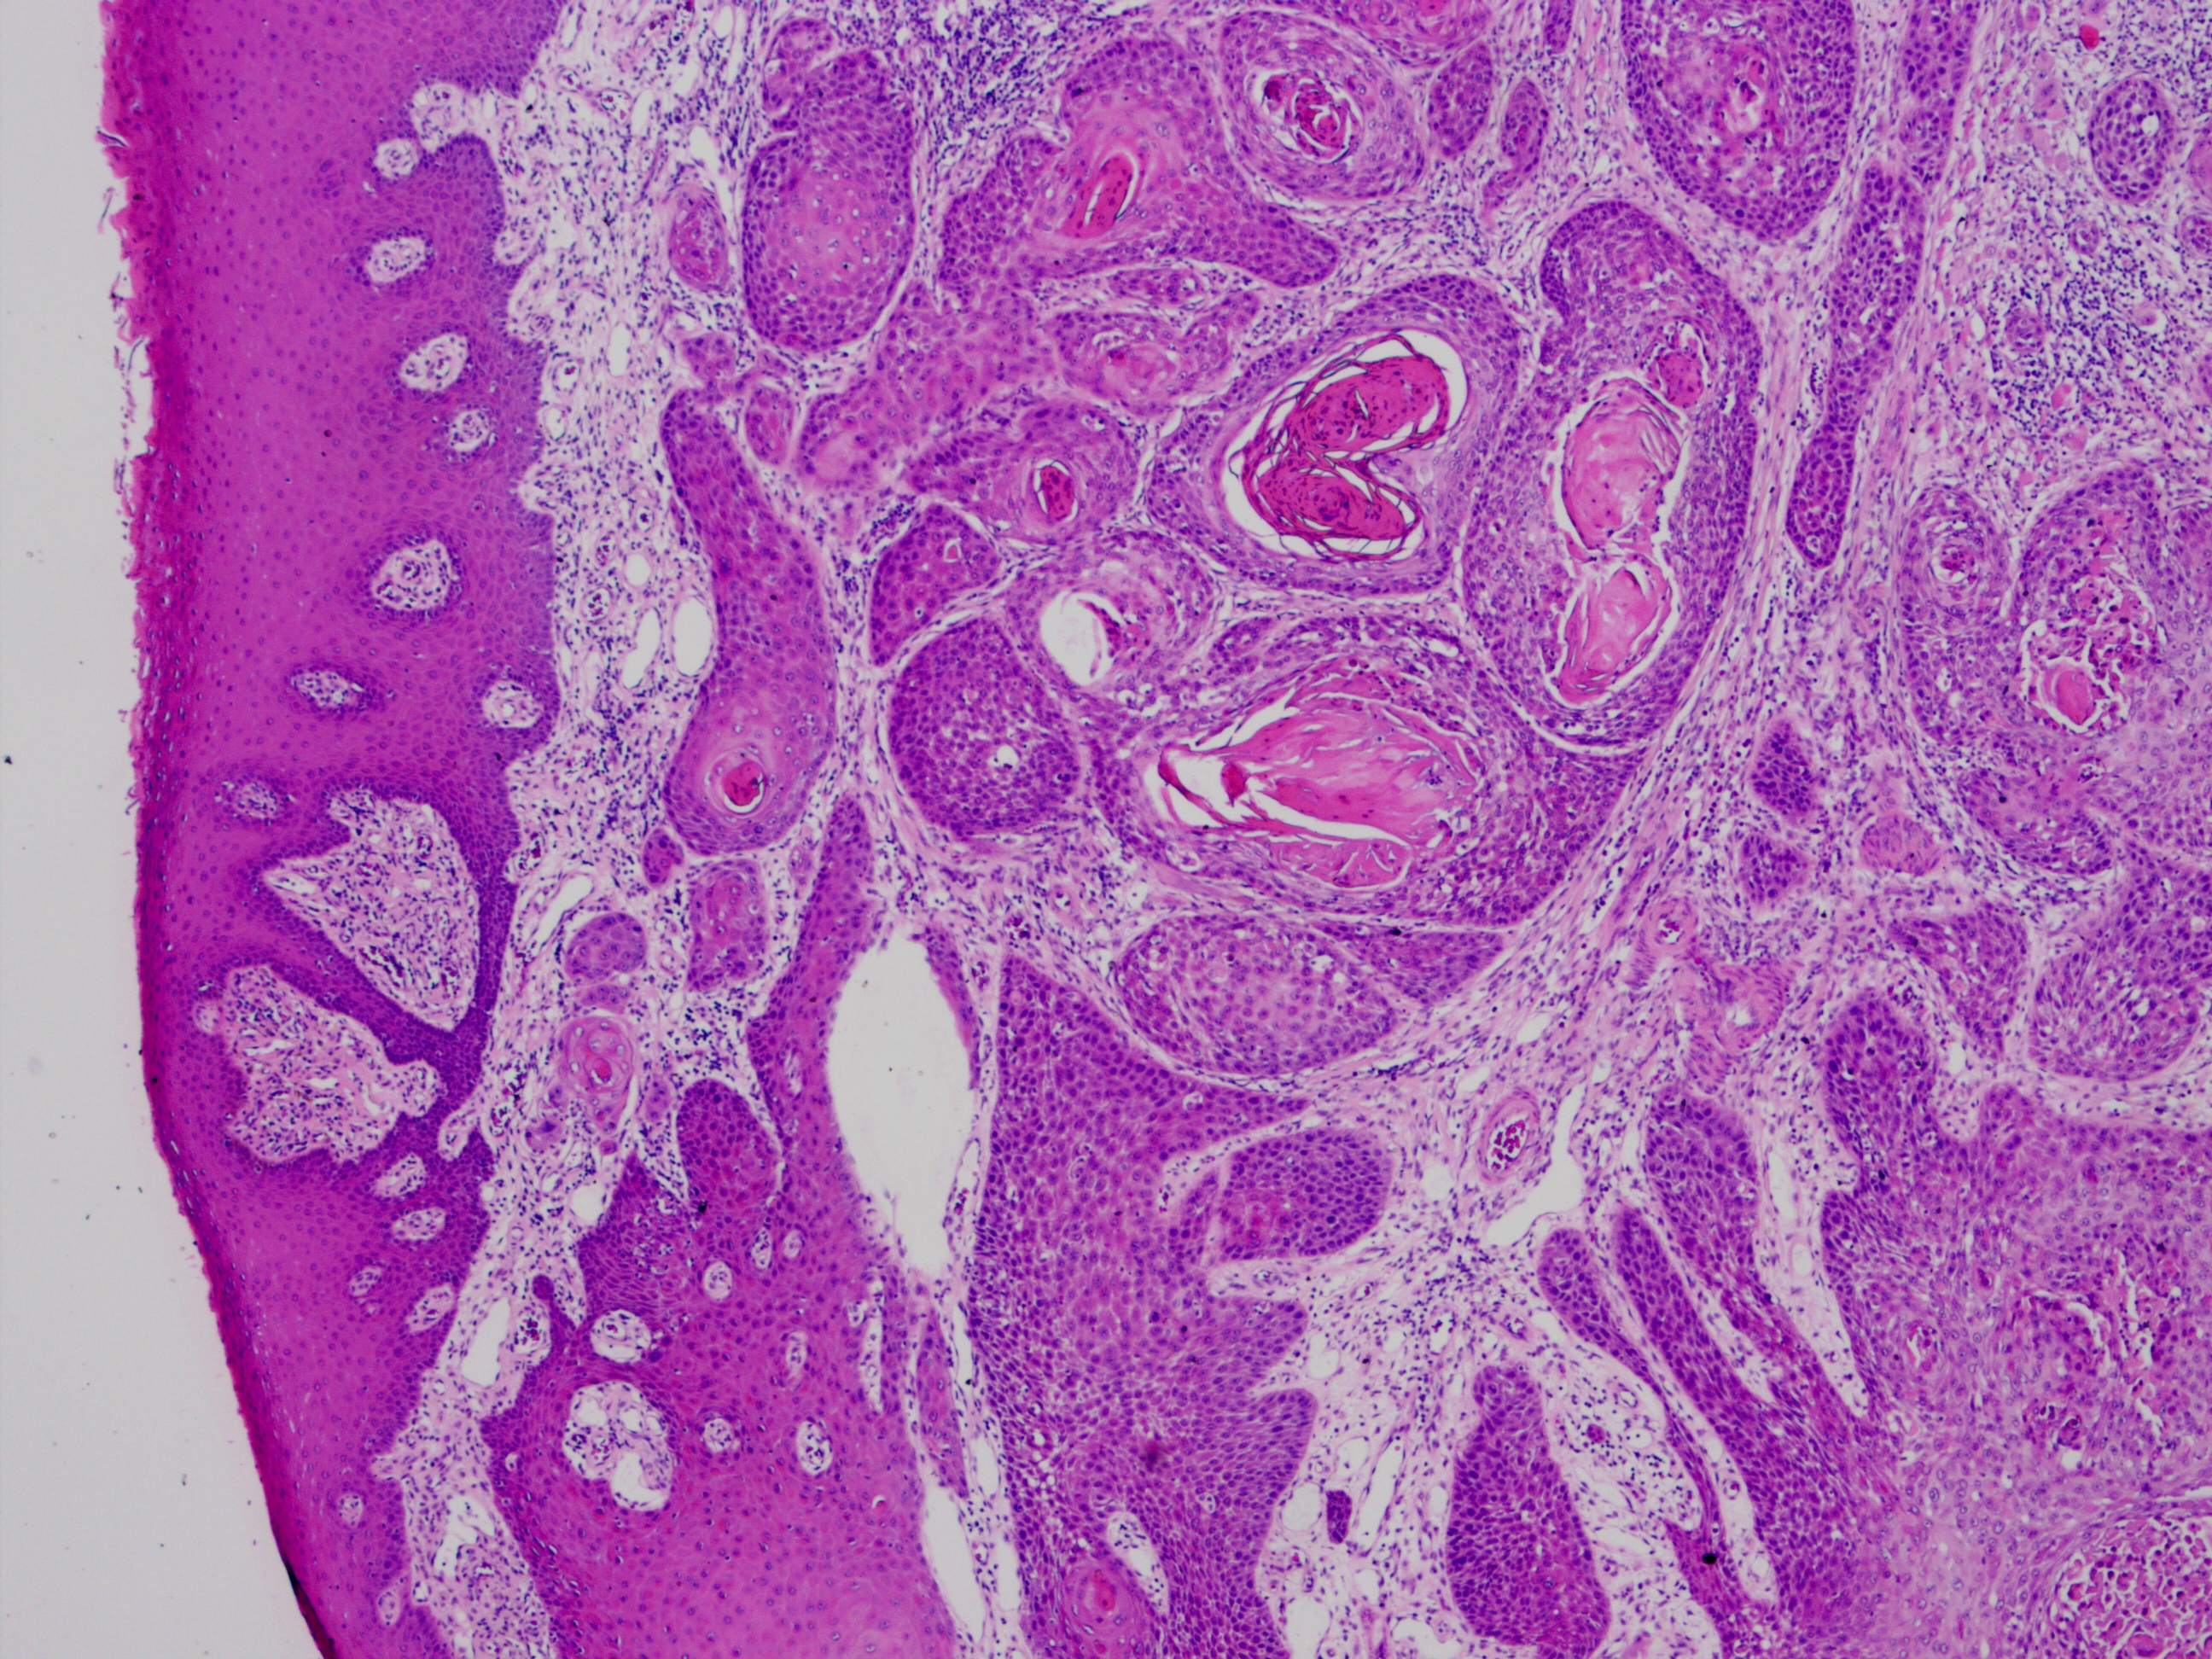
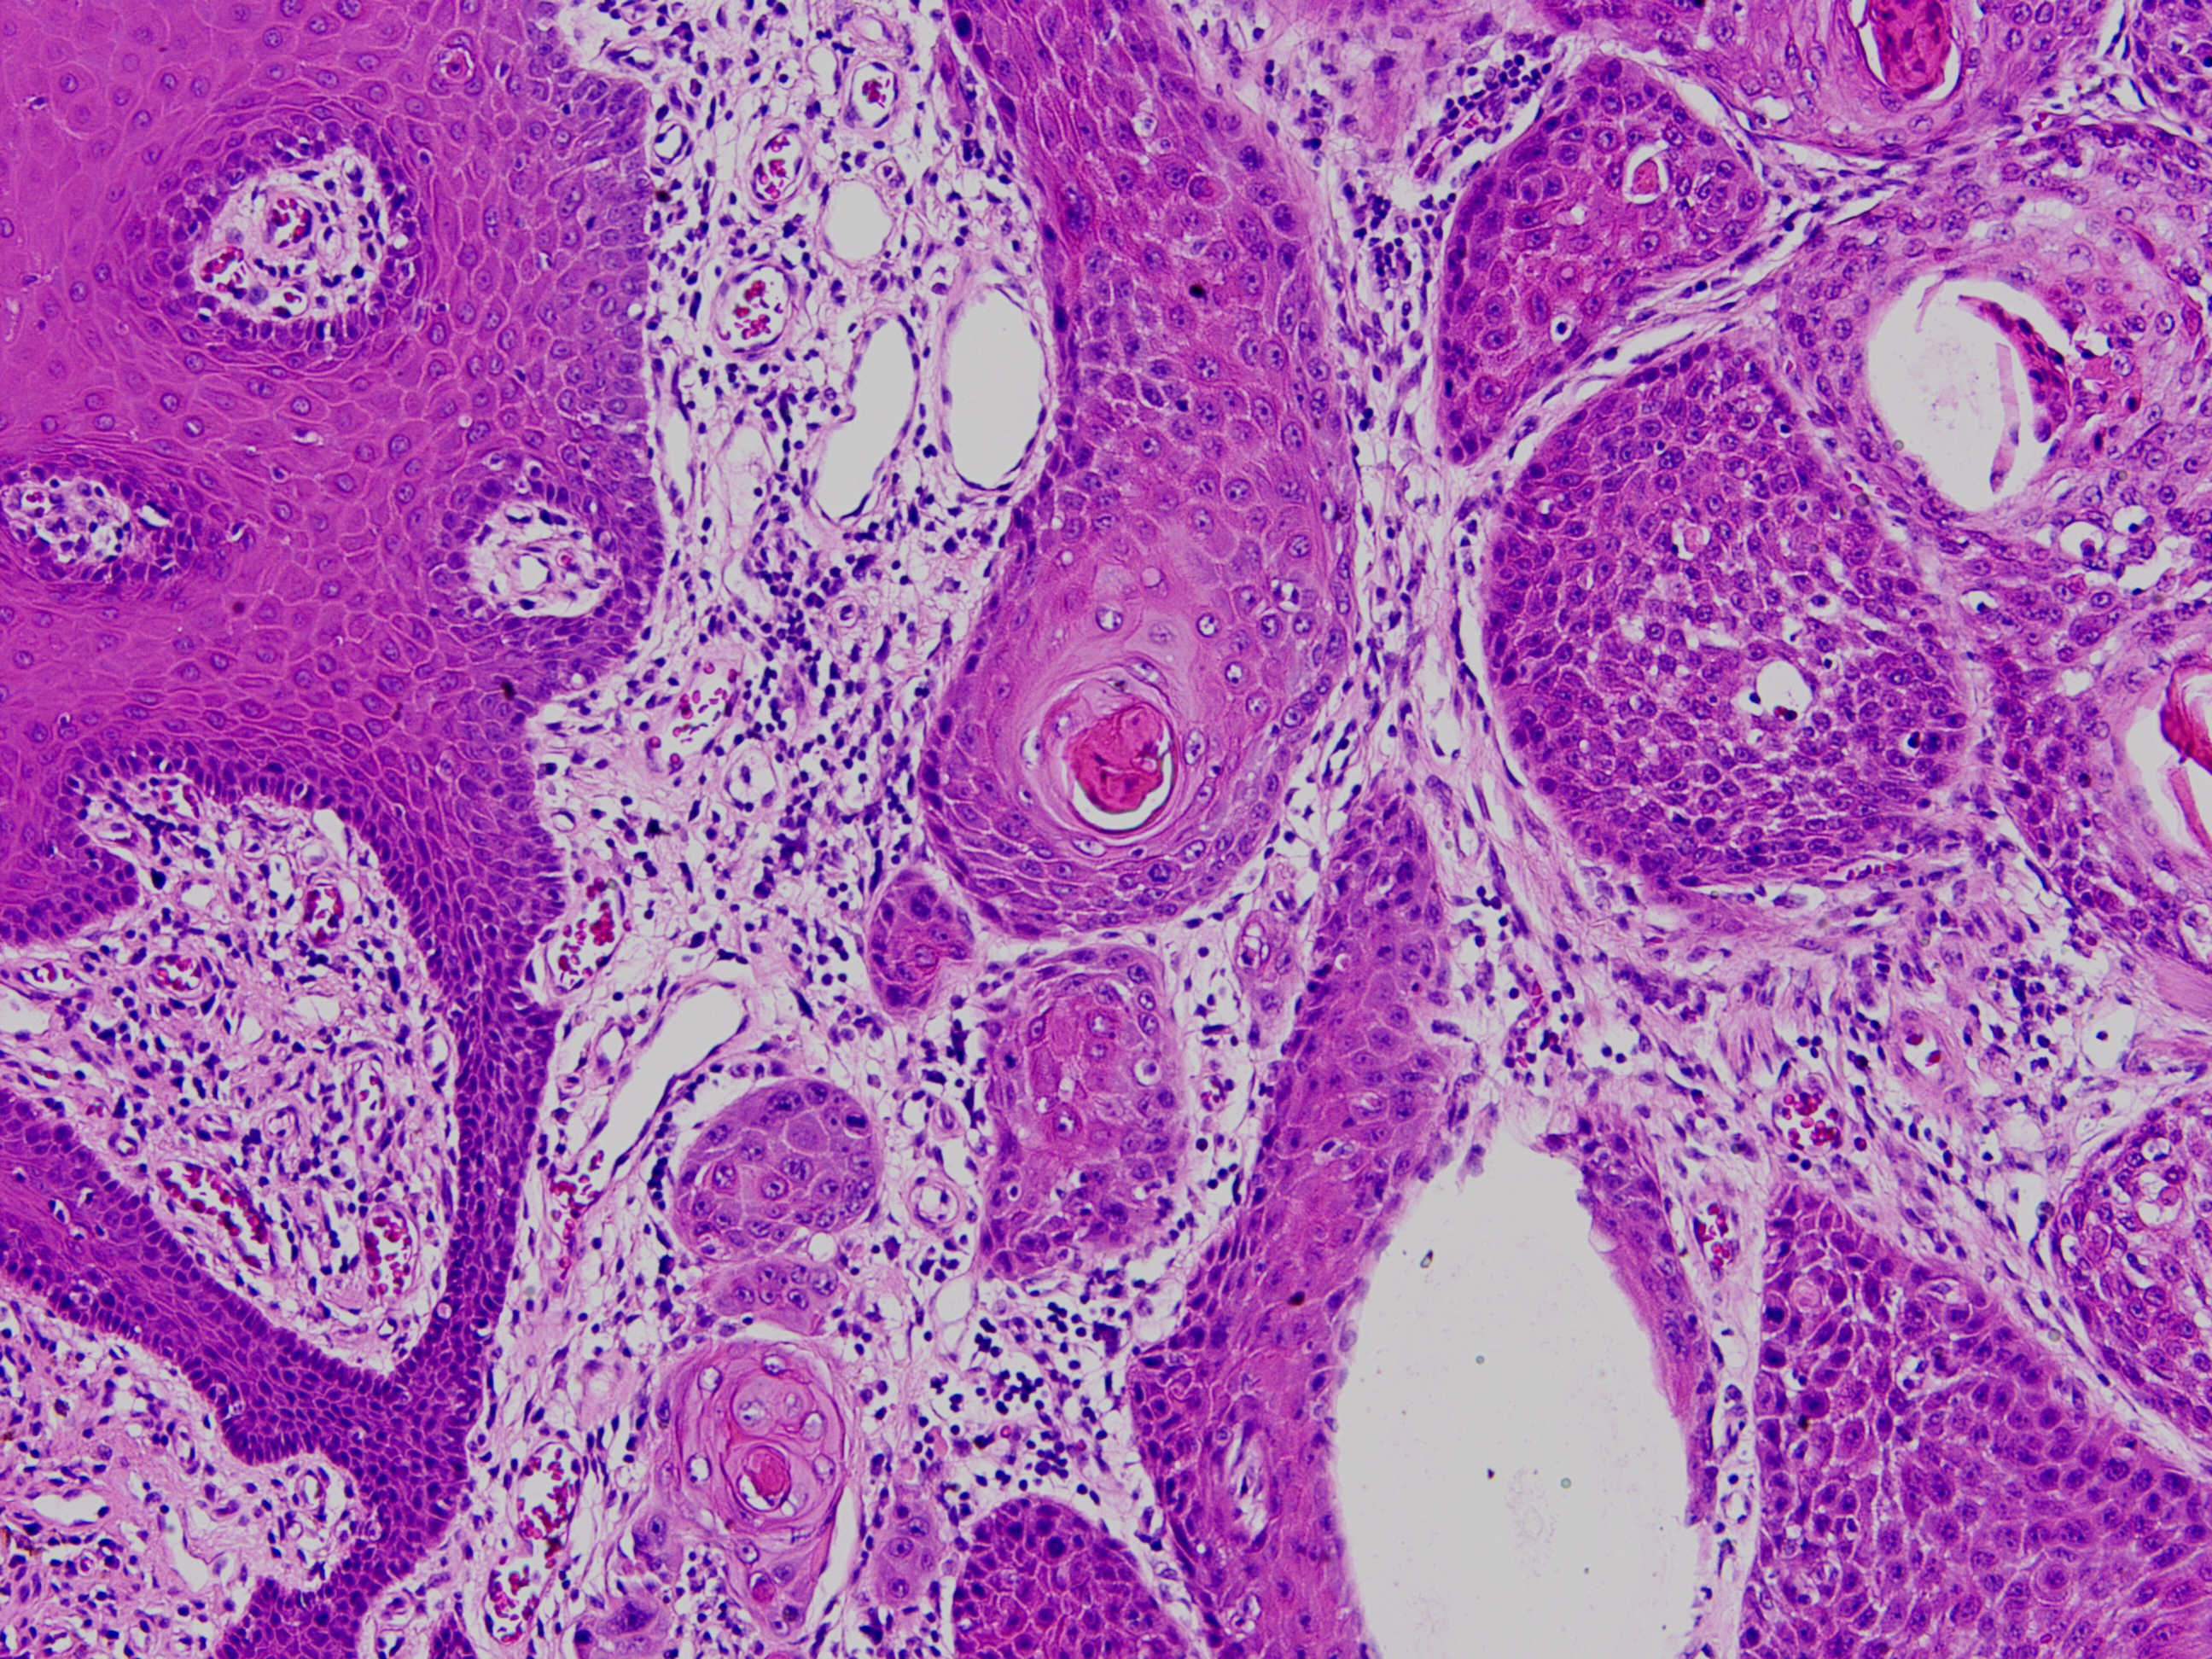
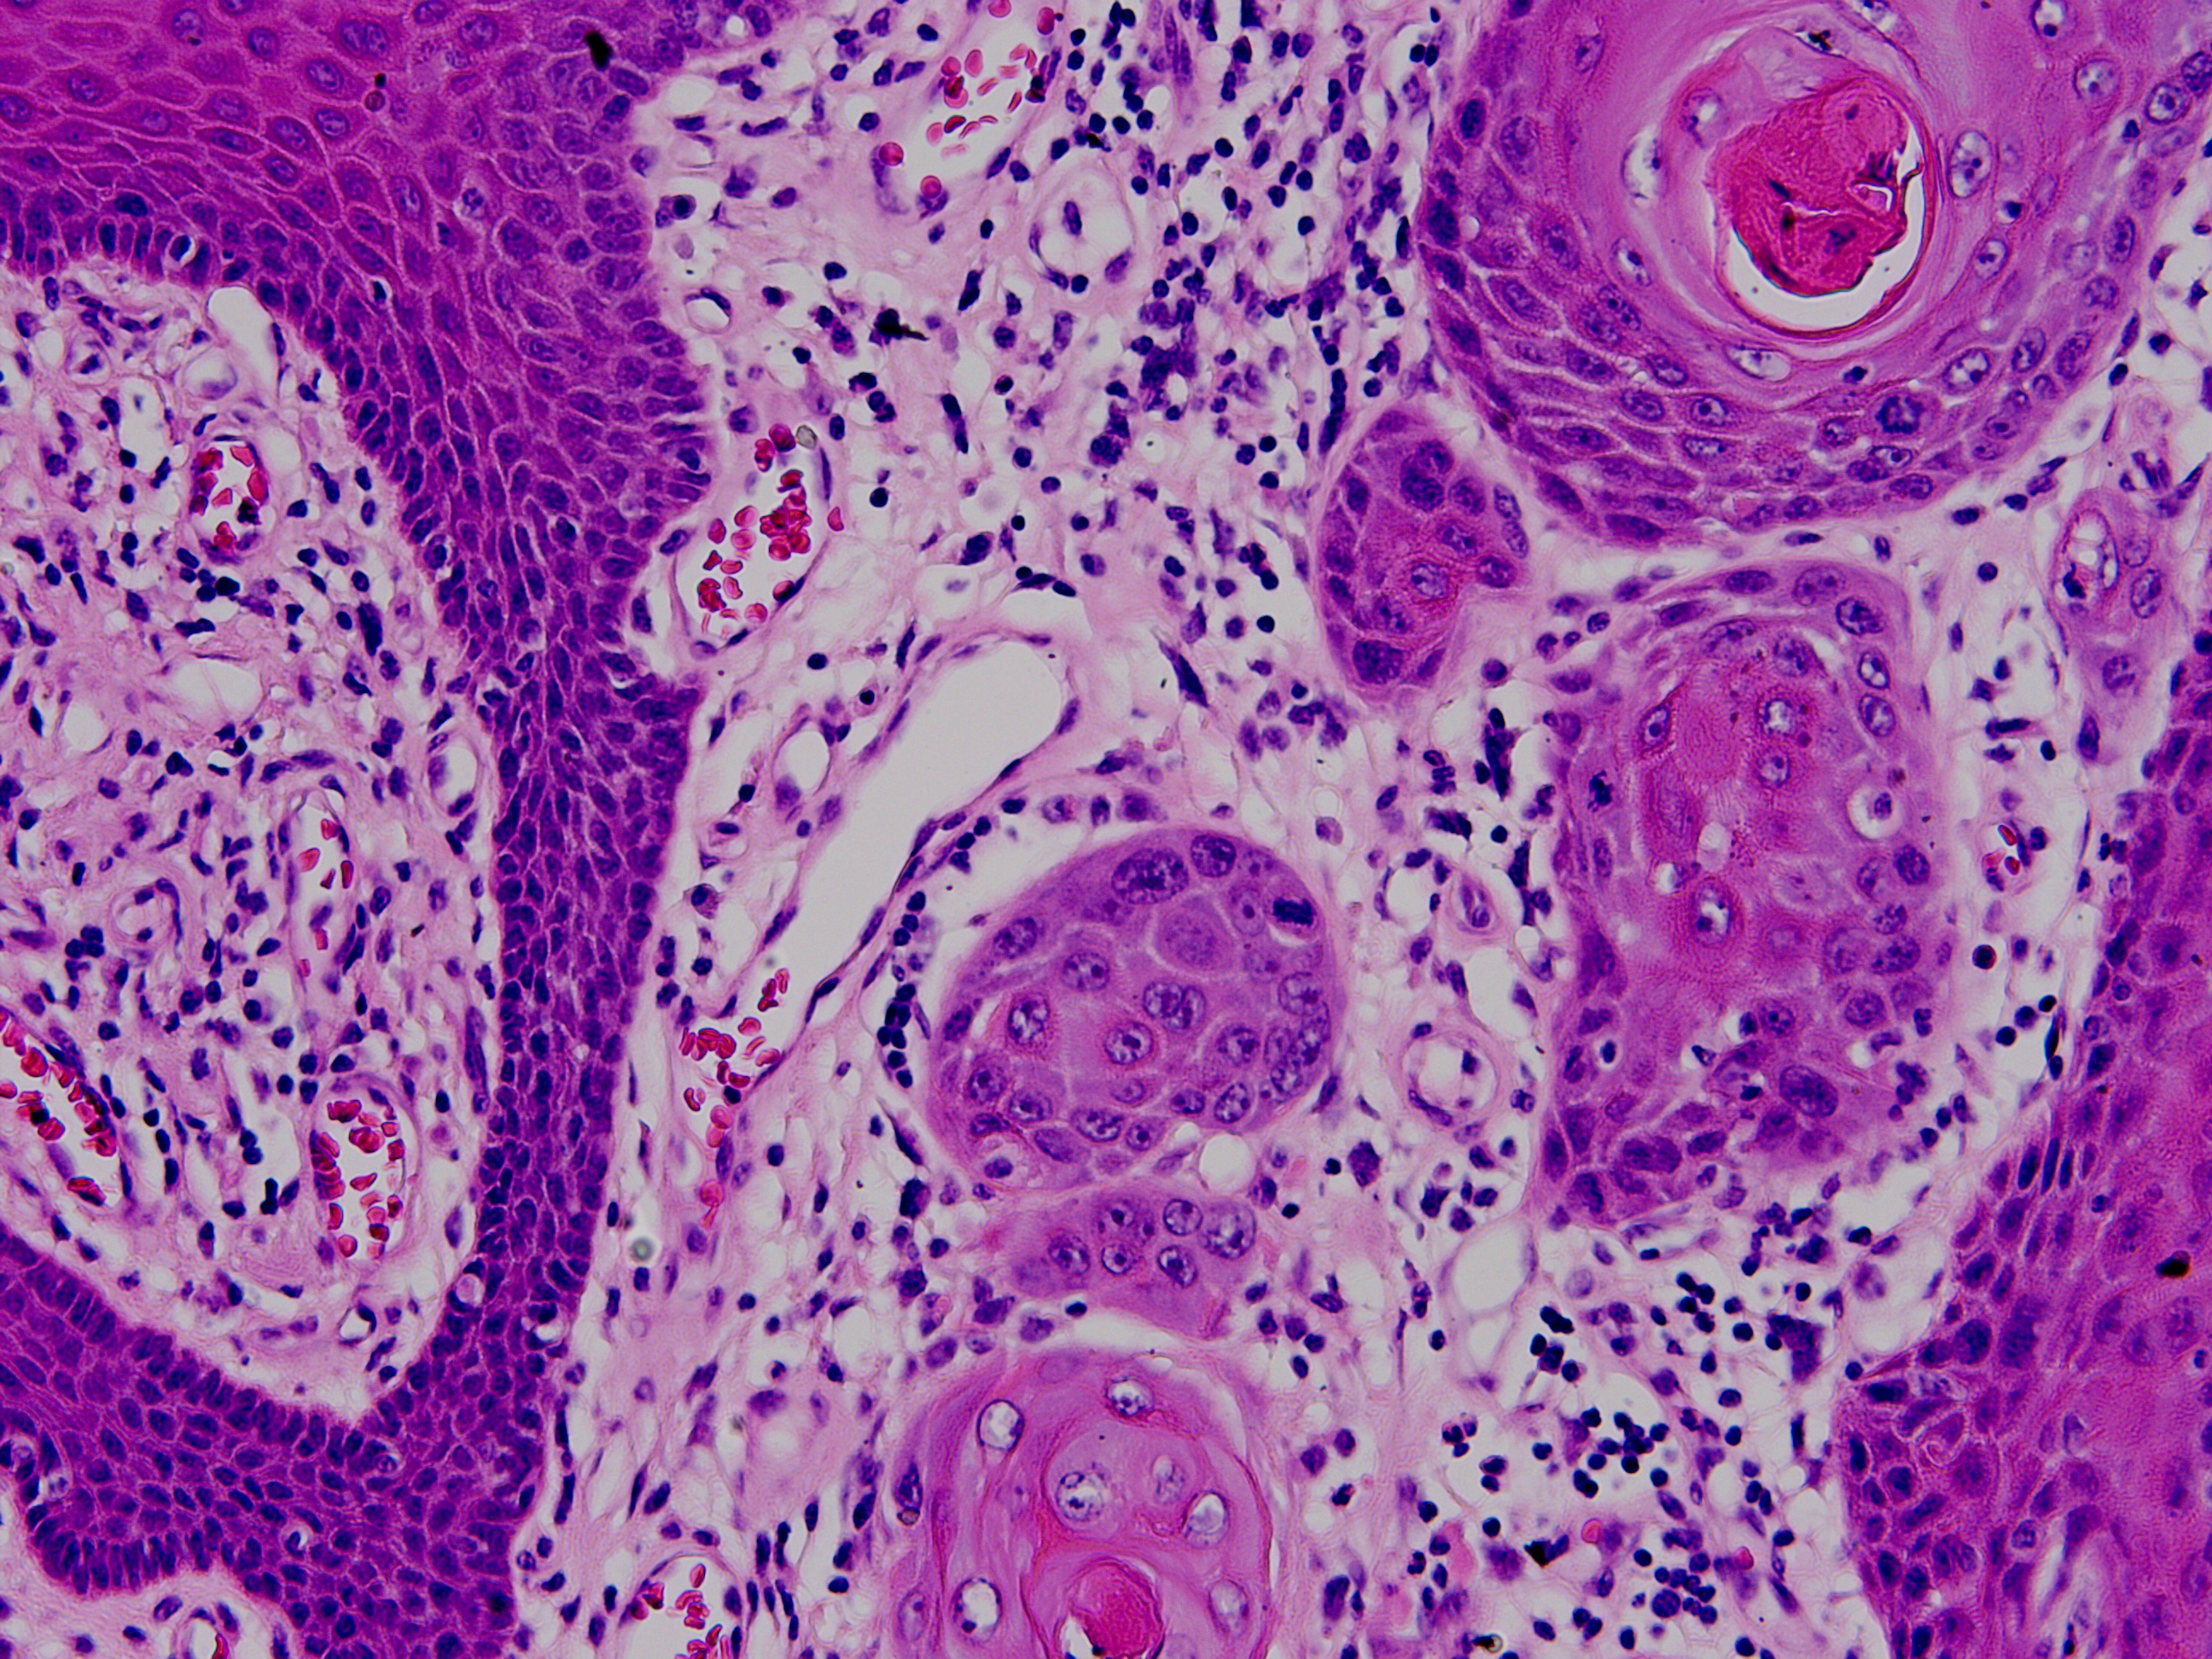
Formalin-fixed, paraffin-embedded tissue from the tongue, stained with H&E; three microscope photos from the tumor at original magnifications of x40, x100 and x200, in that order.
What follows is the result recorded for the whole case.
{"diagnosis": "squamous cell carcinoma", "differentiation": "moderately differentiated"}